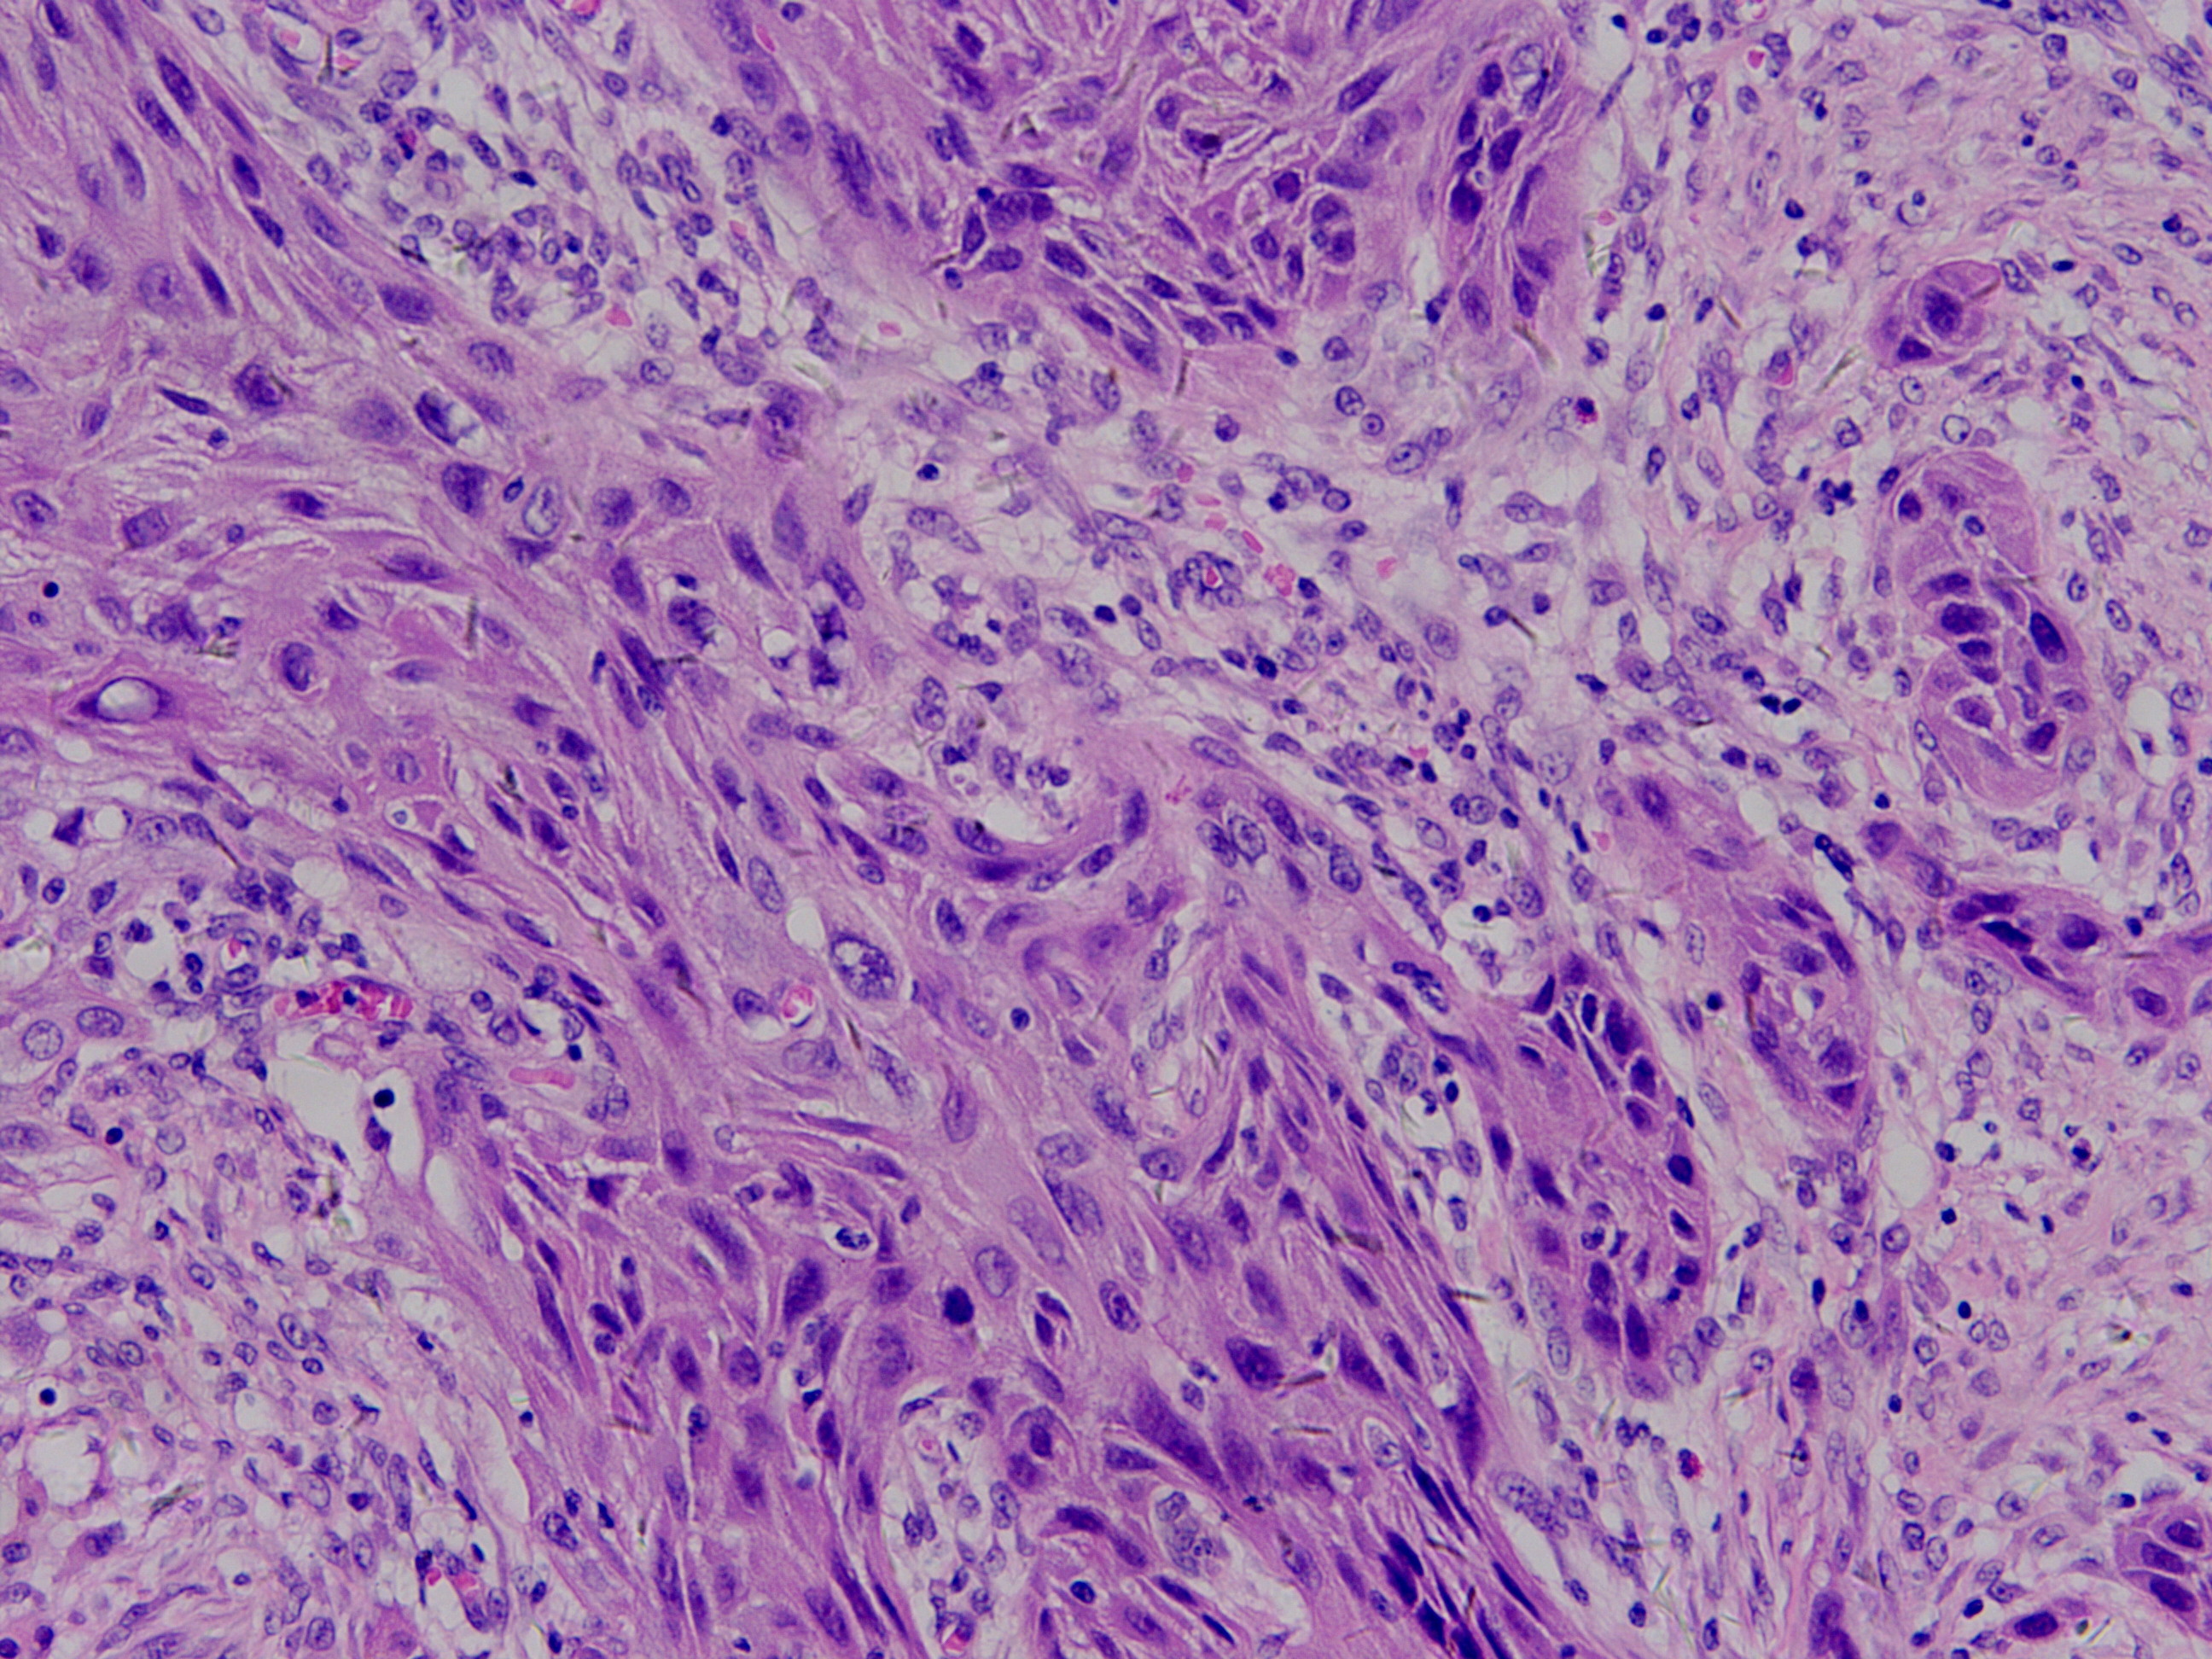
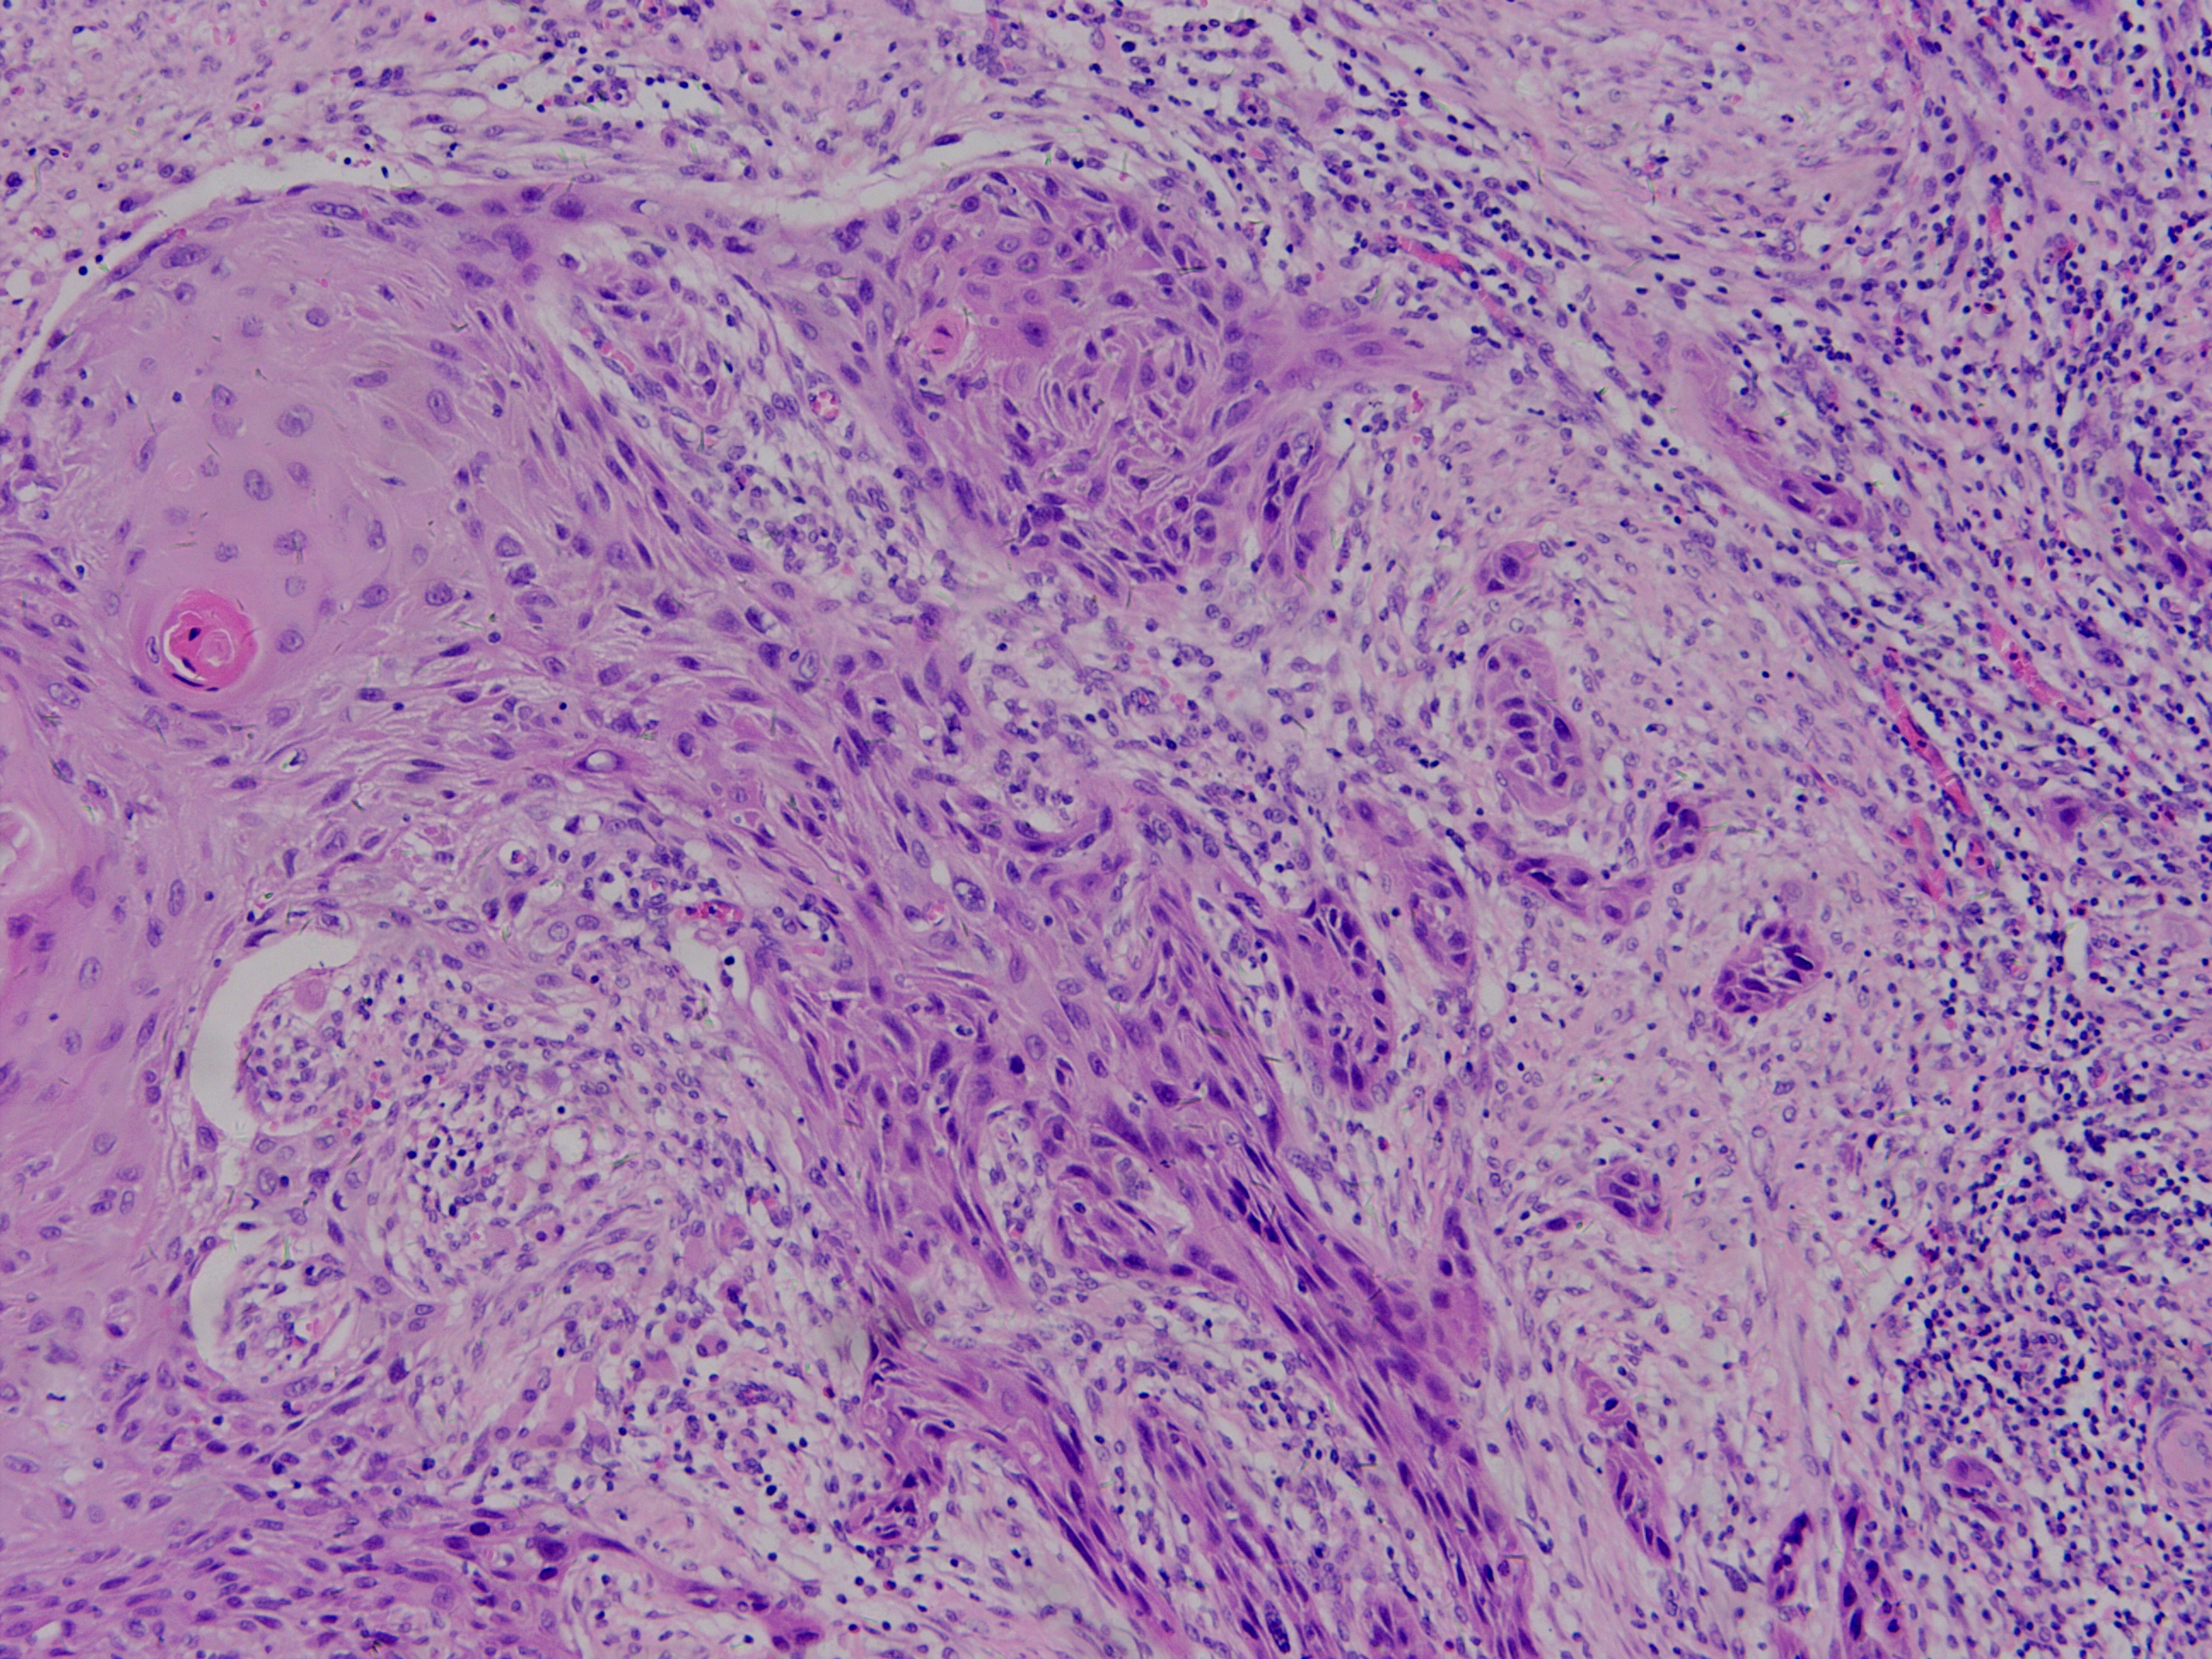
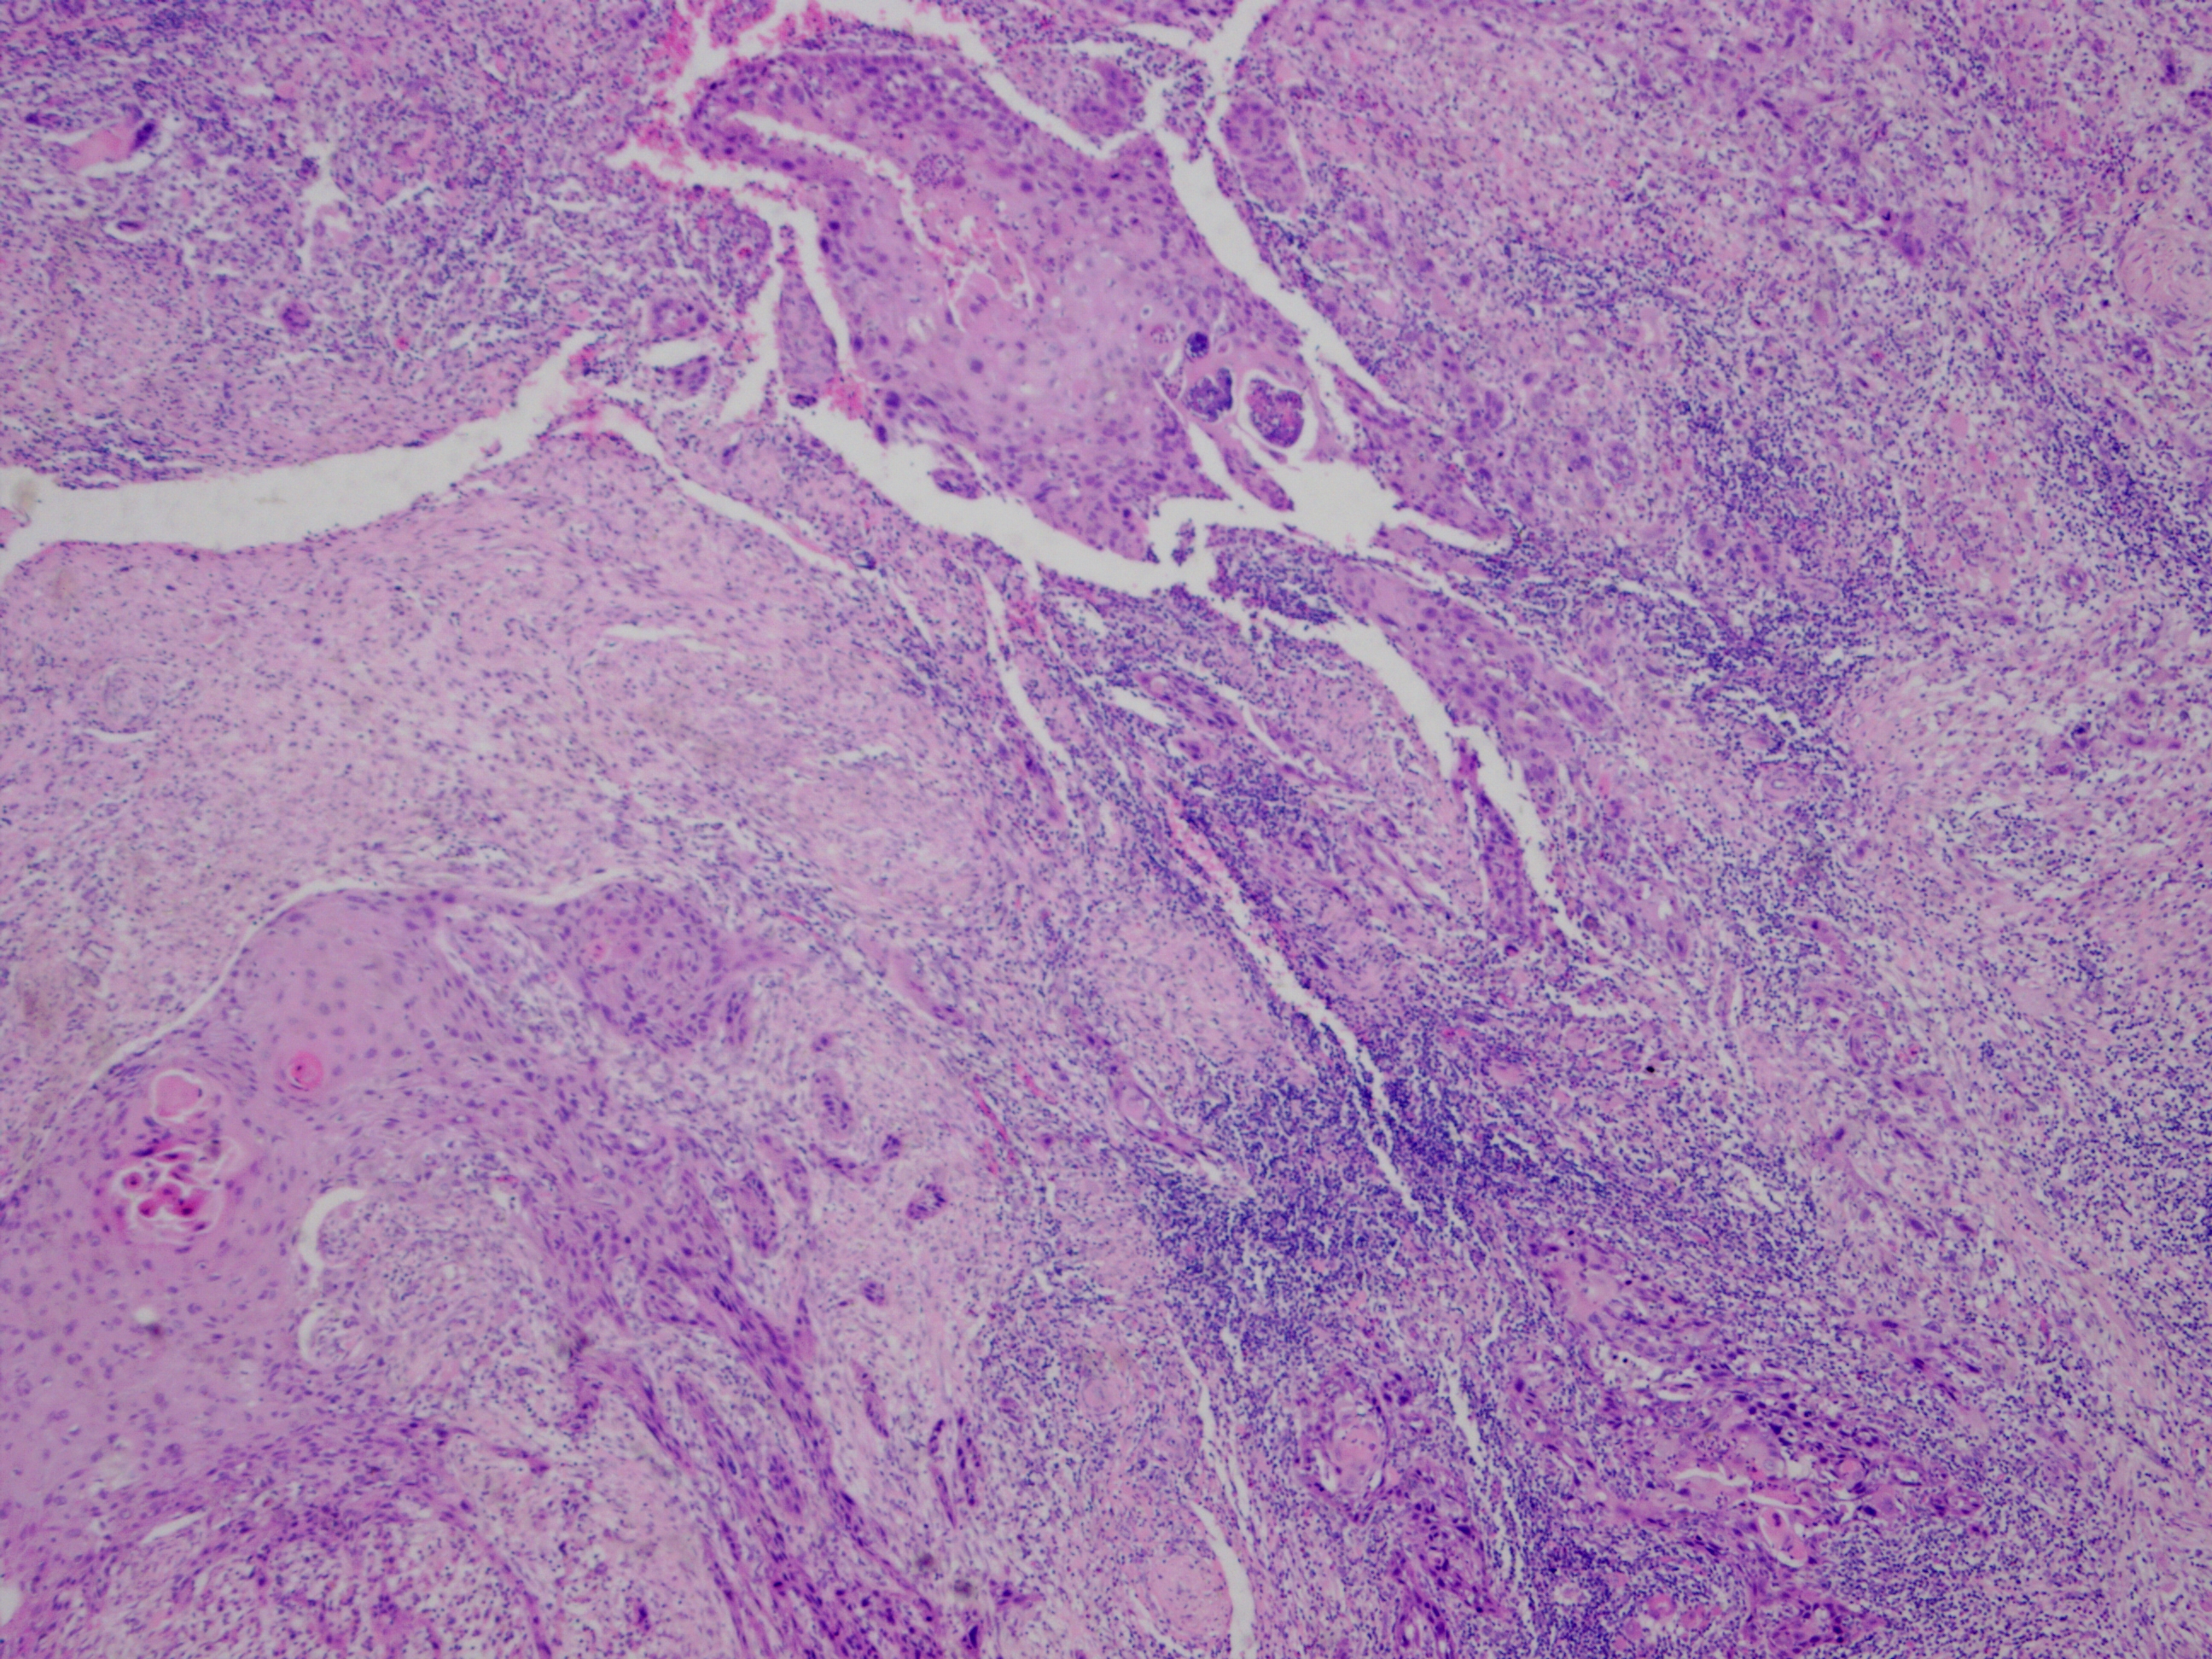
Three views of one area at ×200, ×100 and ×40, in that order: a lesion removed from the tongue, stained with H&E, showing the center of the lesion.
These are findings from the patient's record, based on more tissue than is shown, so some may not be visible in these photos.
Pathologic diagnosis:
Moderately differentiated squamous cell carcinoma (G2).
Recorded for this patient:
The record shows no perineural invasion, vascular invasion or regional lymph node metastasis. The record gives the surgical margin as negative.